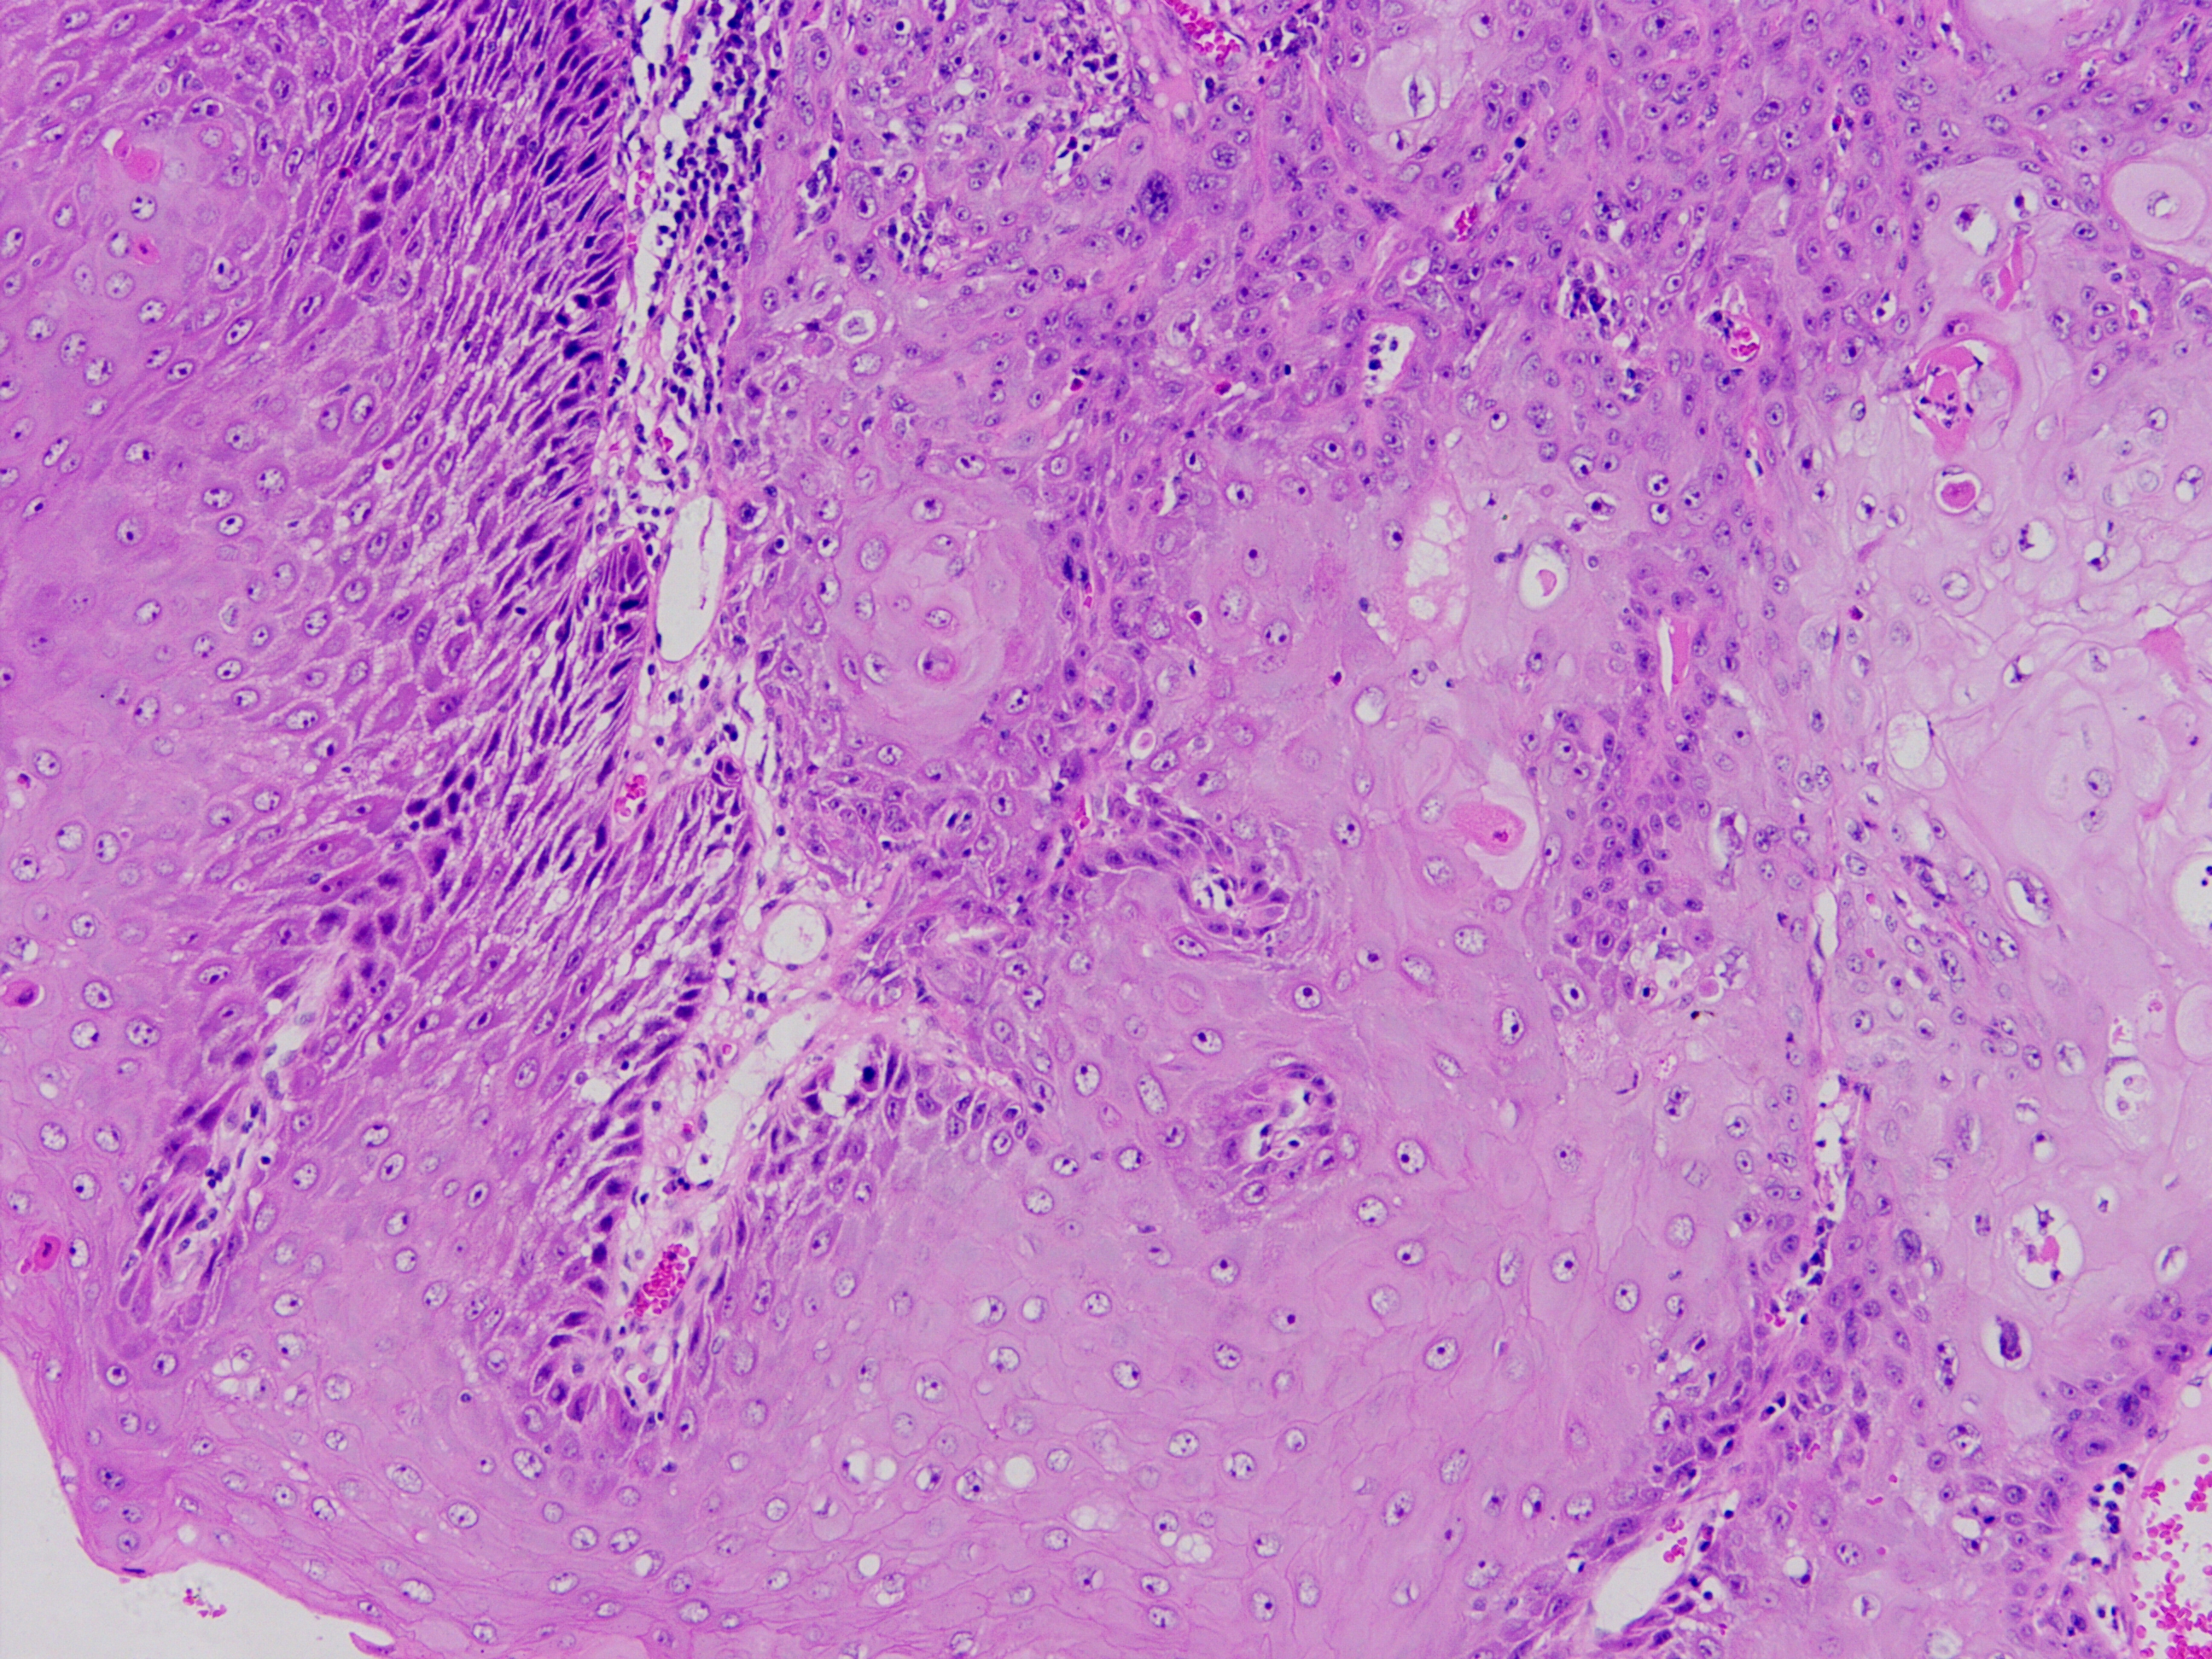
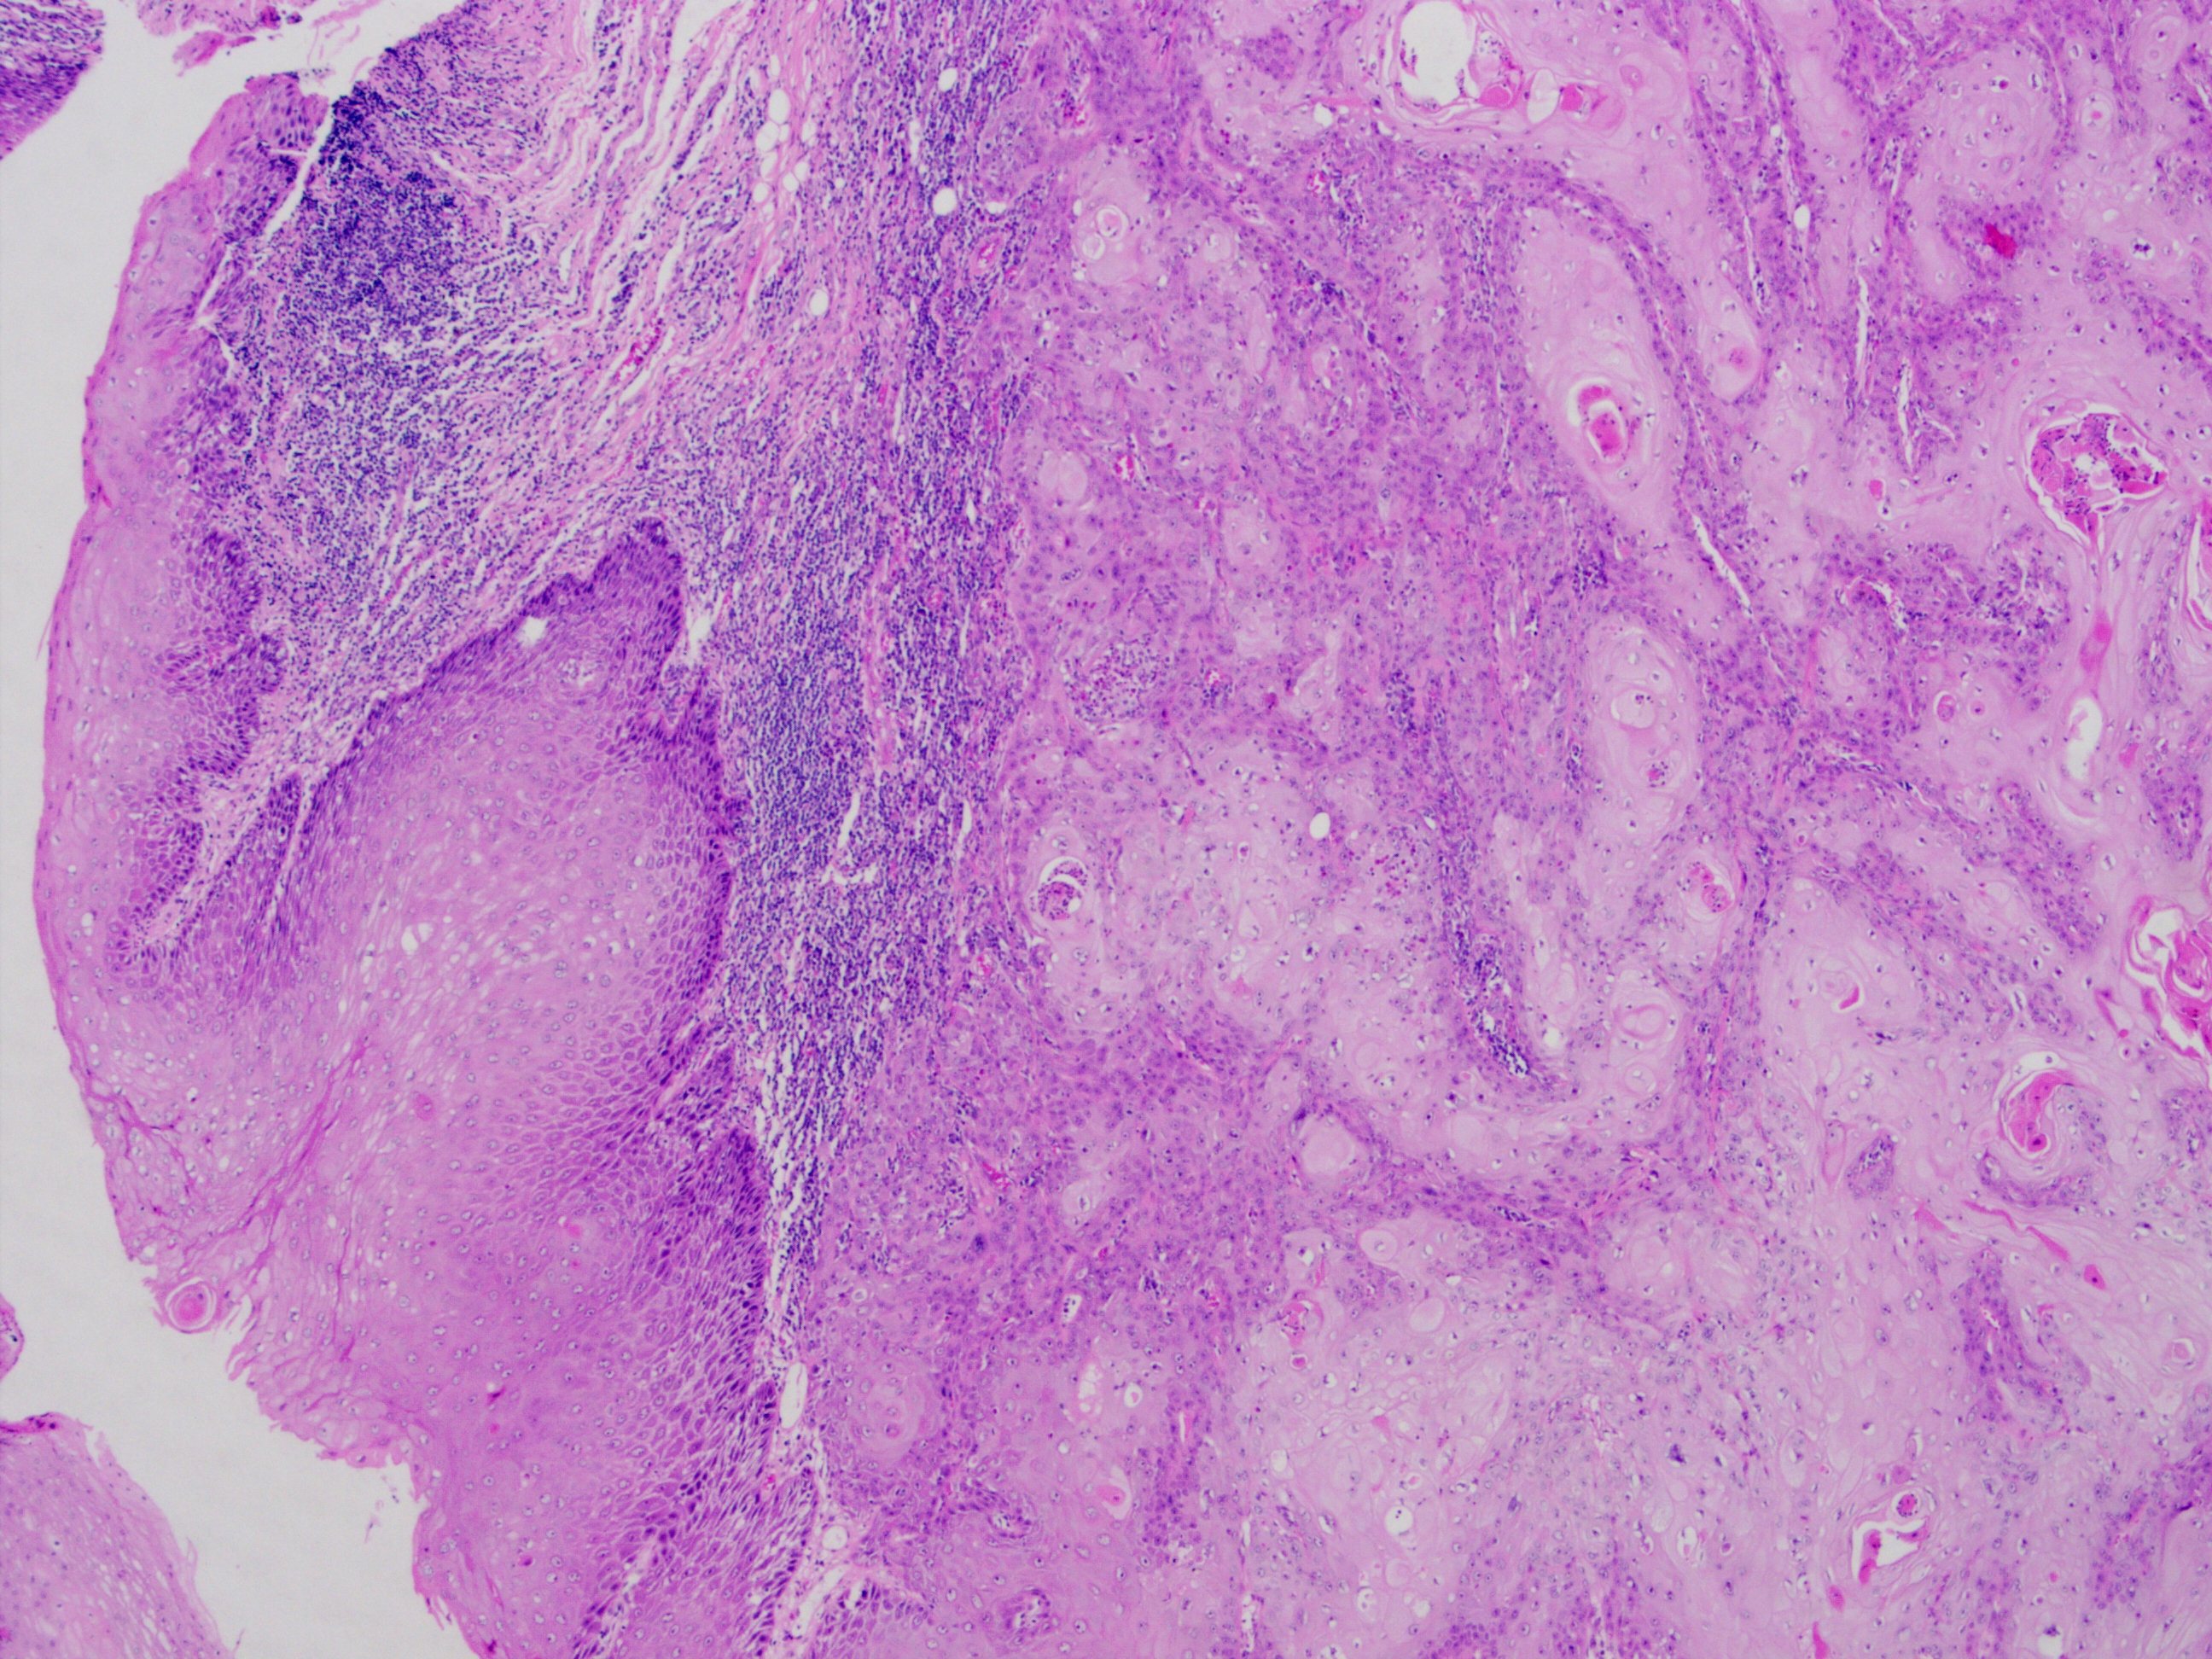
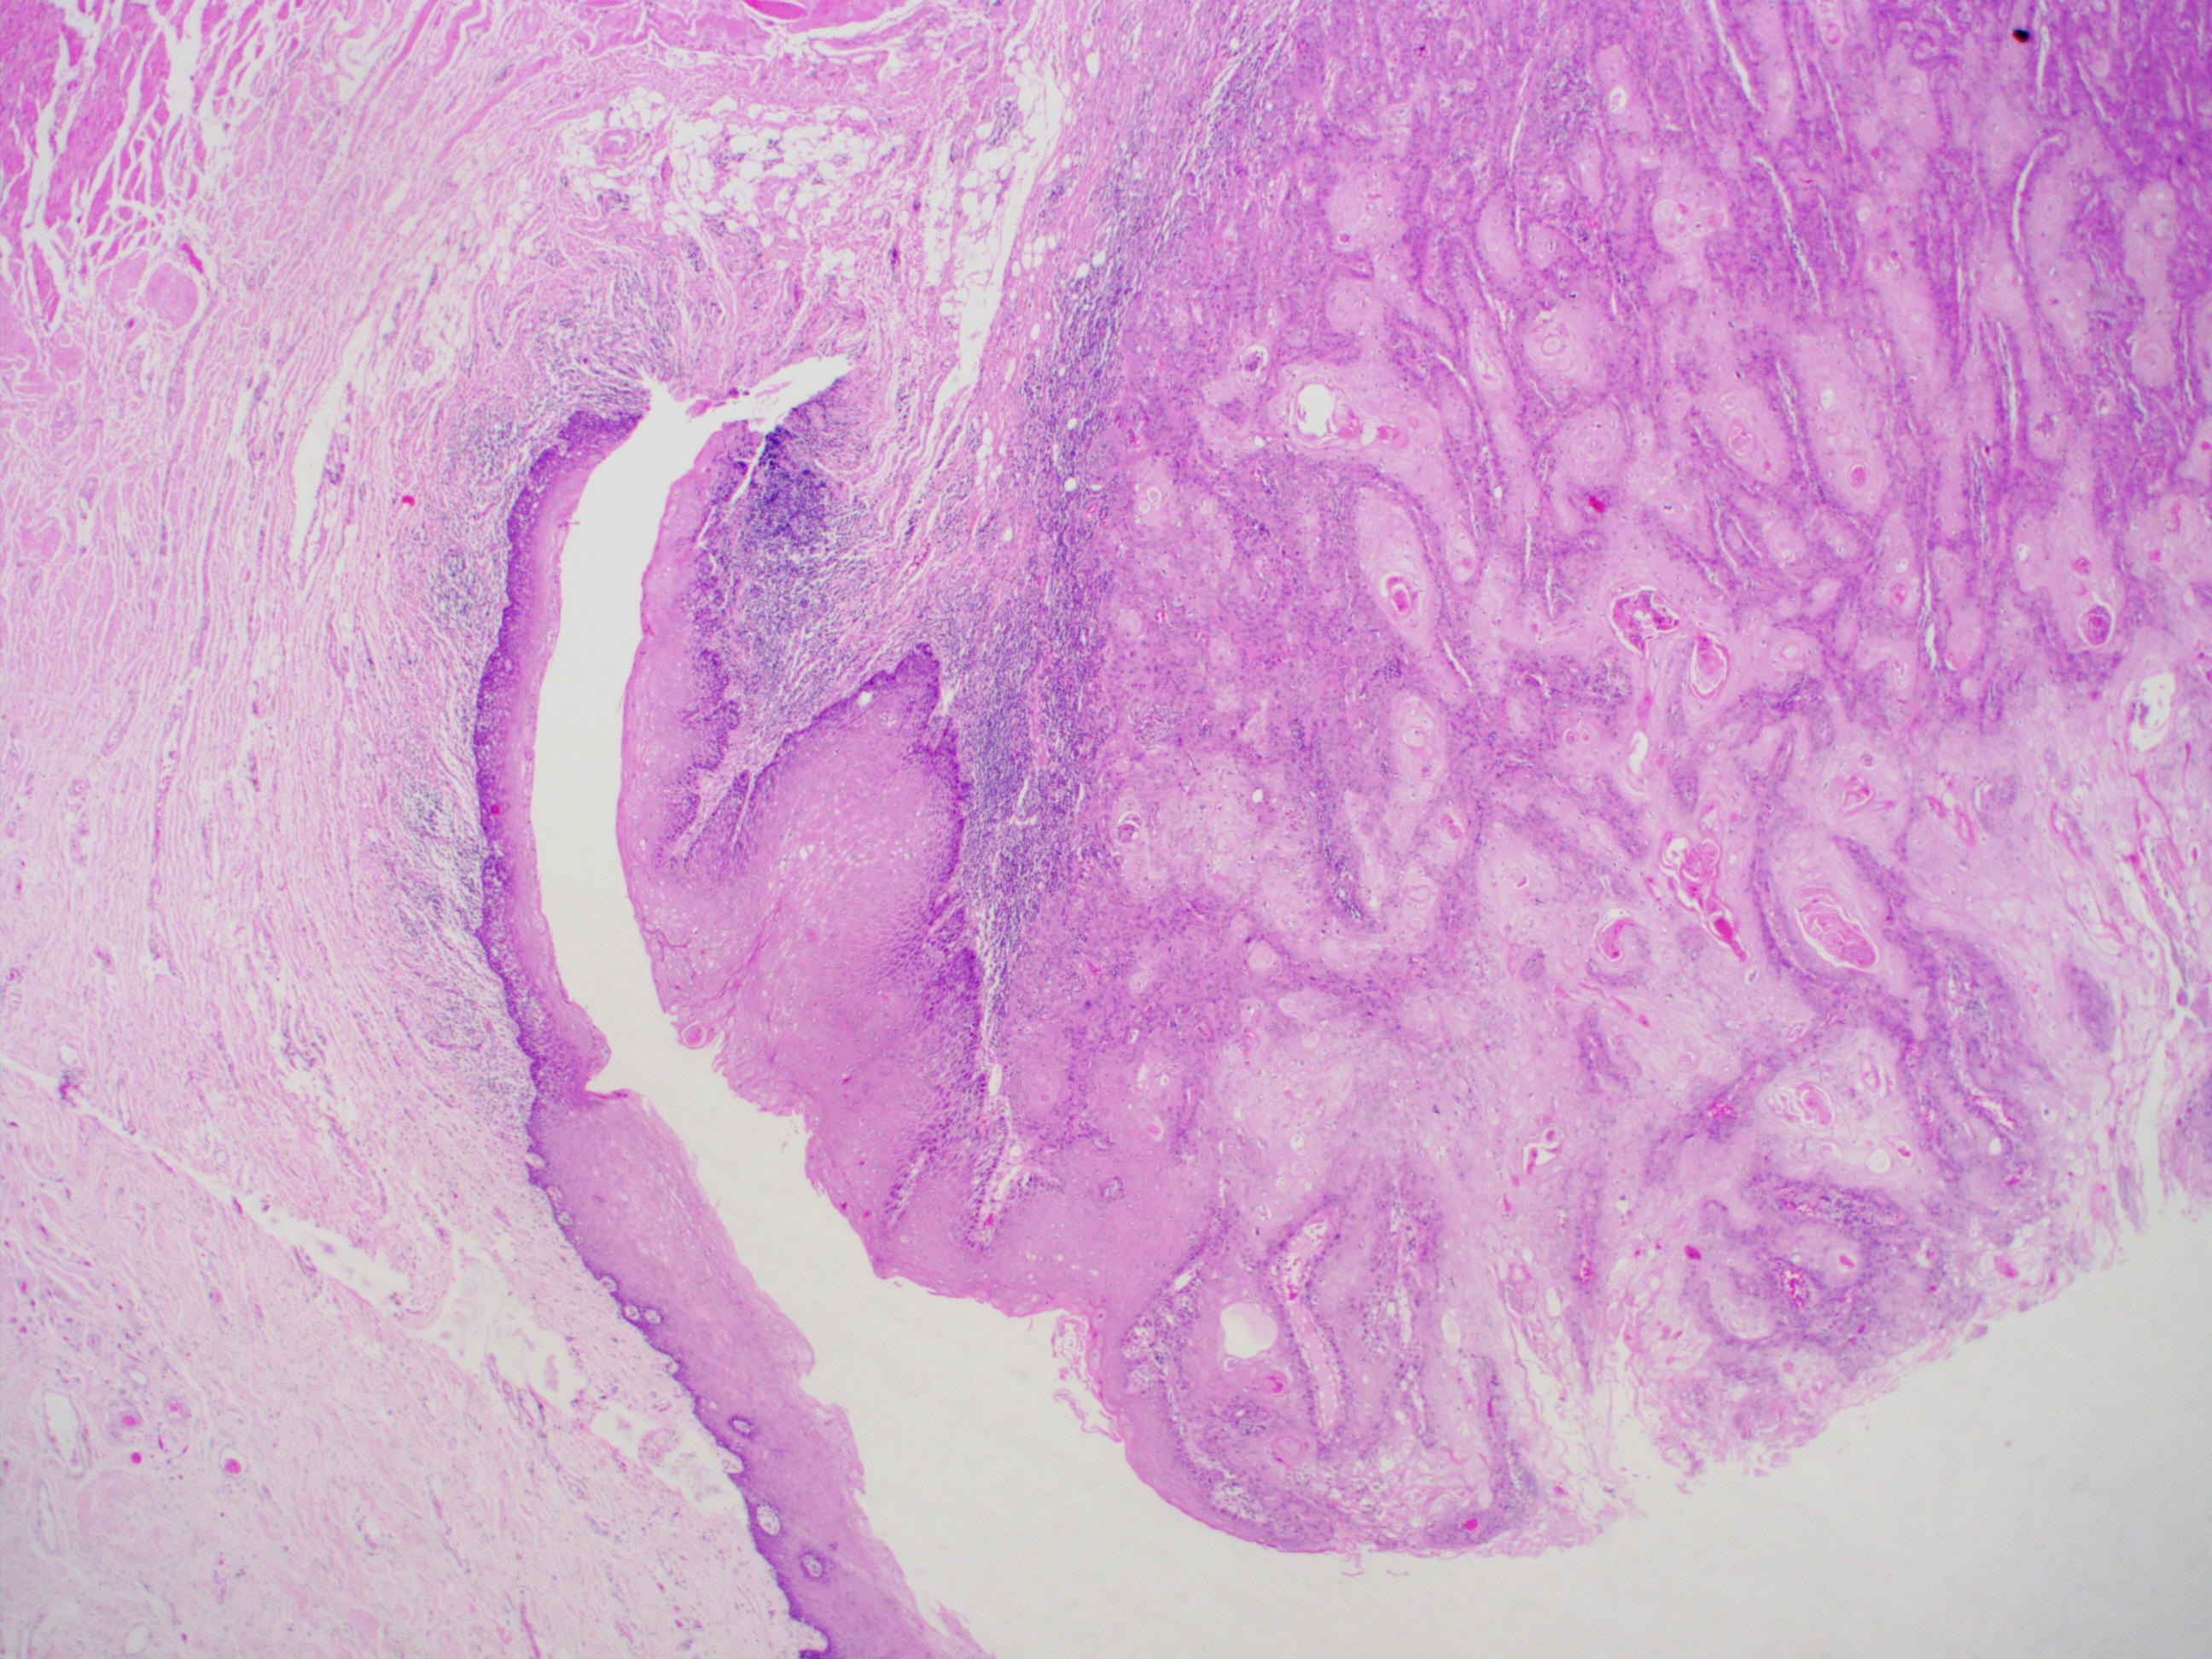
H&E section from the buccal mucosa showing the tumor using 10x, 4x and 2x objectives, in that order.
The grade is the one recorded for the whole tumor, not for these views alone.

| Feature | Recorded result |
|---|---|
| Diagnosis | oral squamous cell carcinoma |
| Histologic grade | well differentiated |